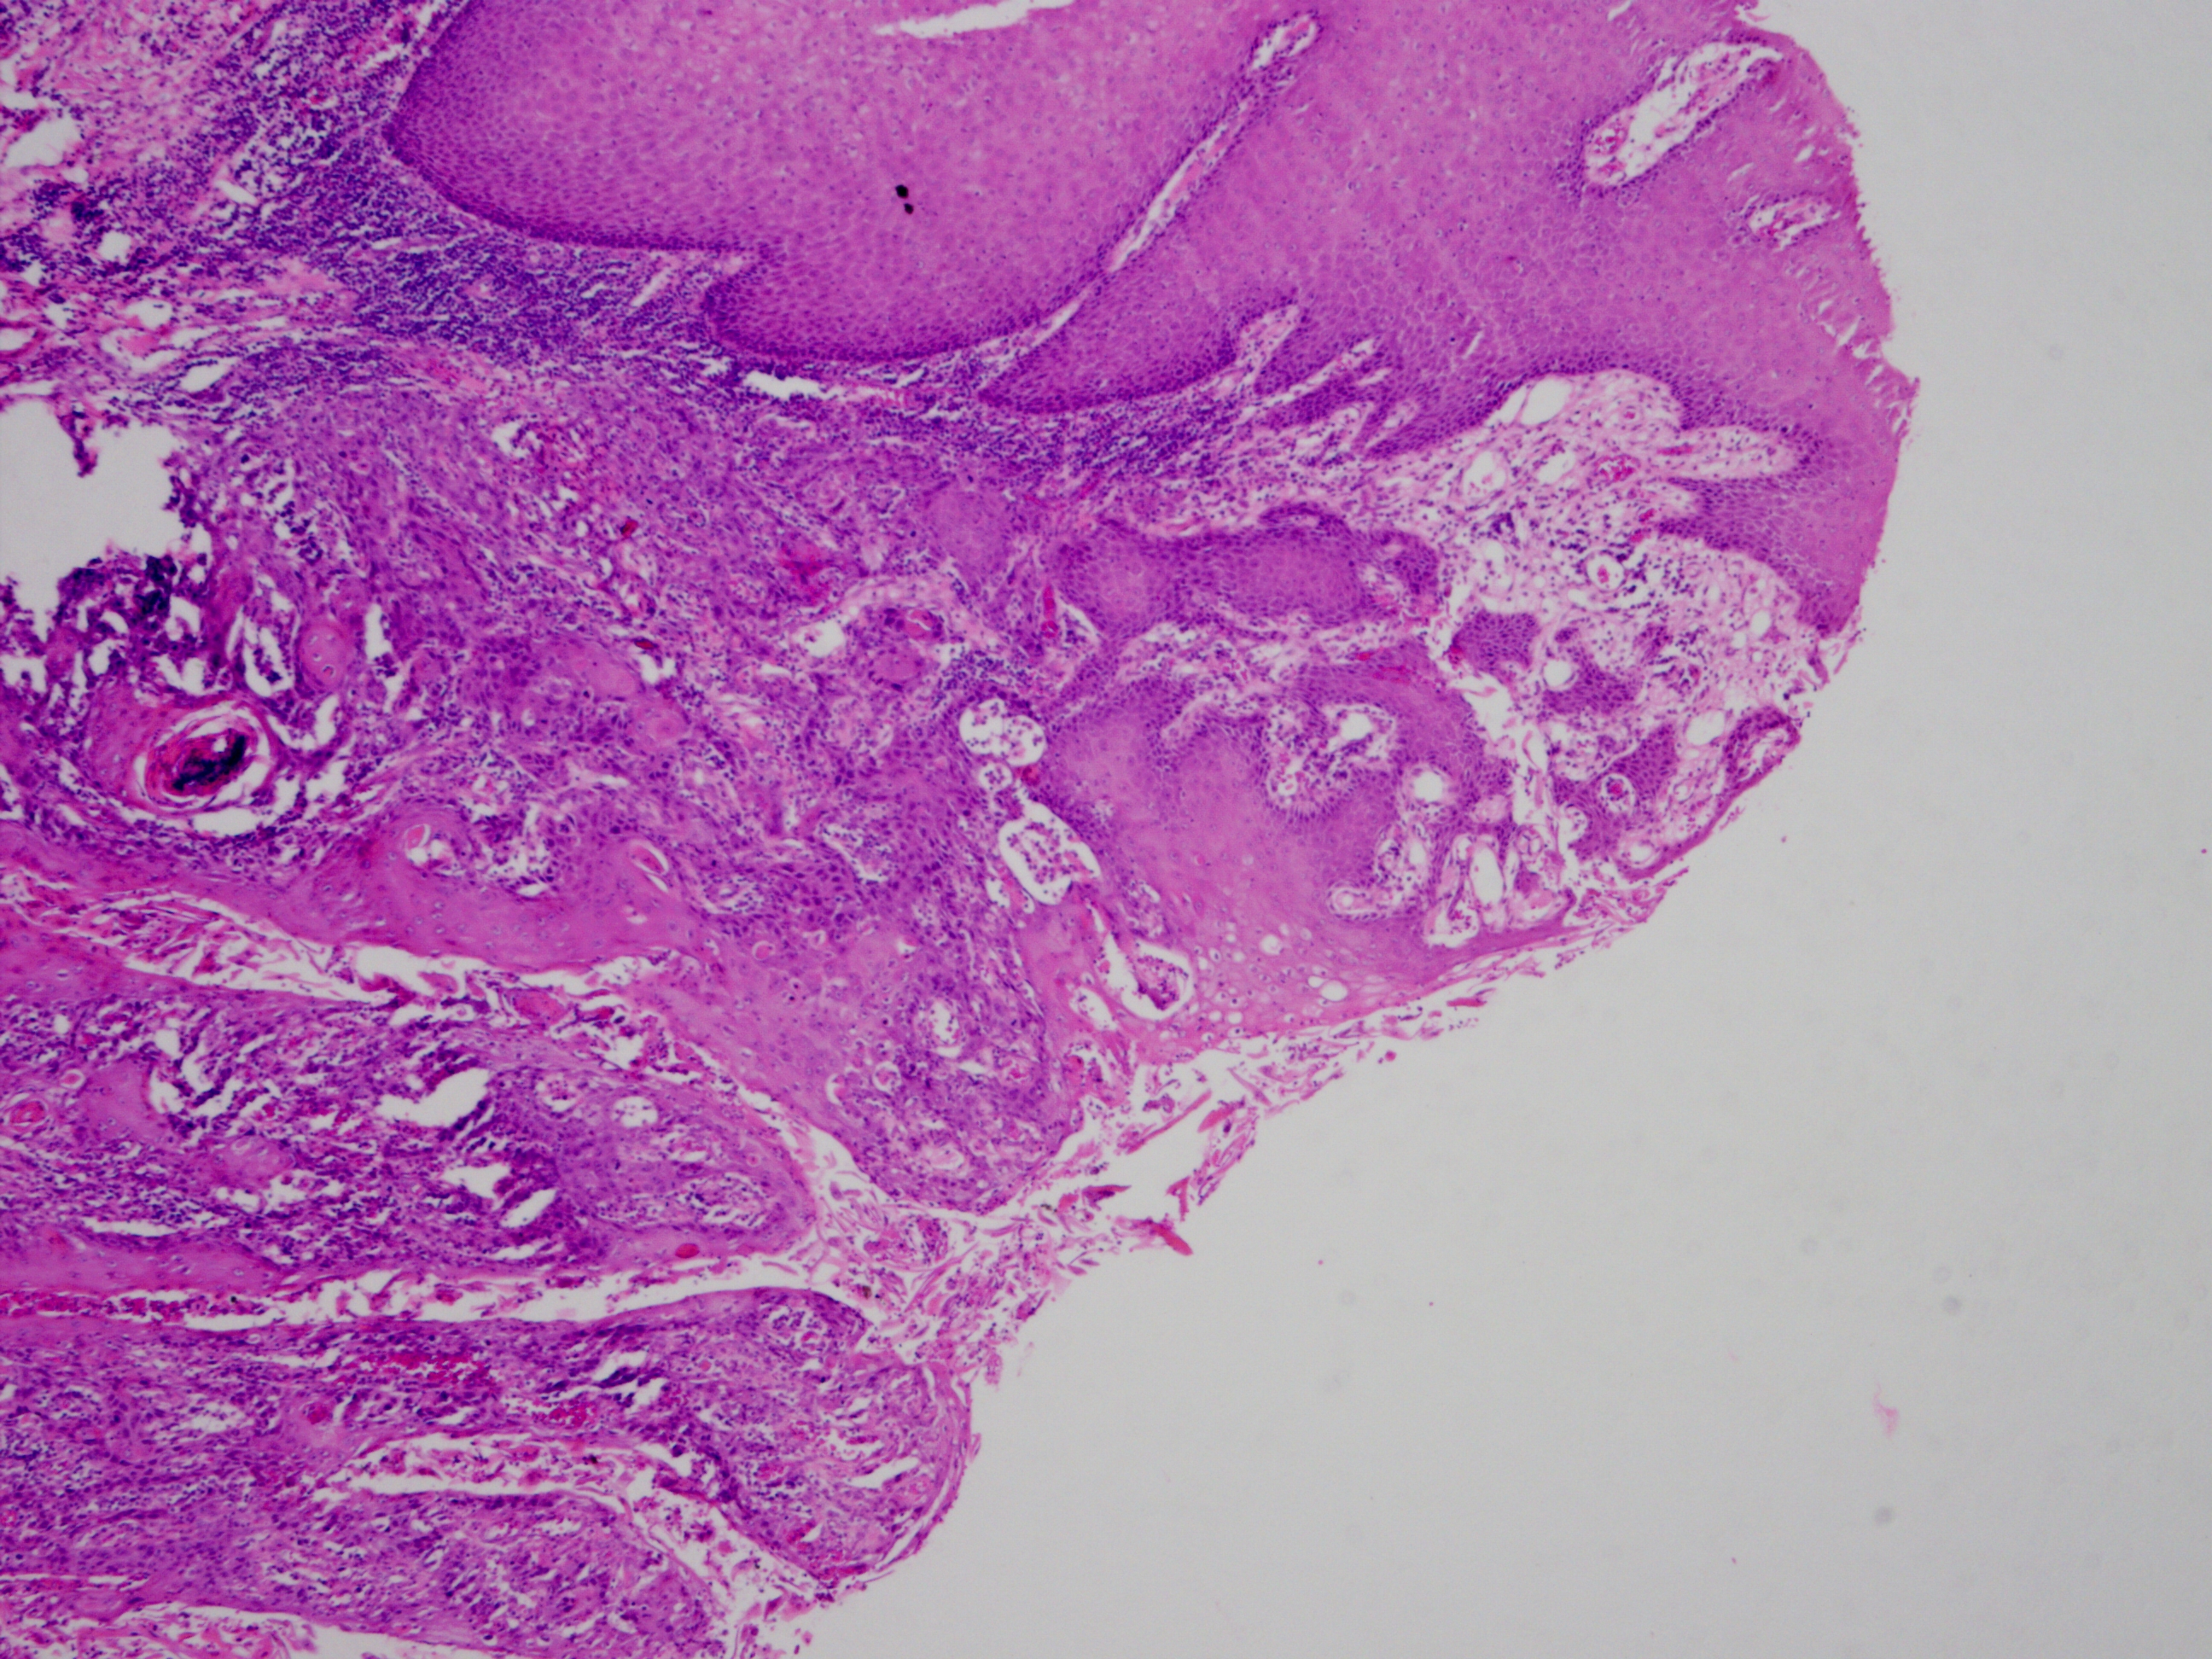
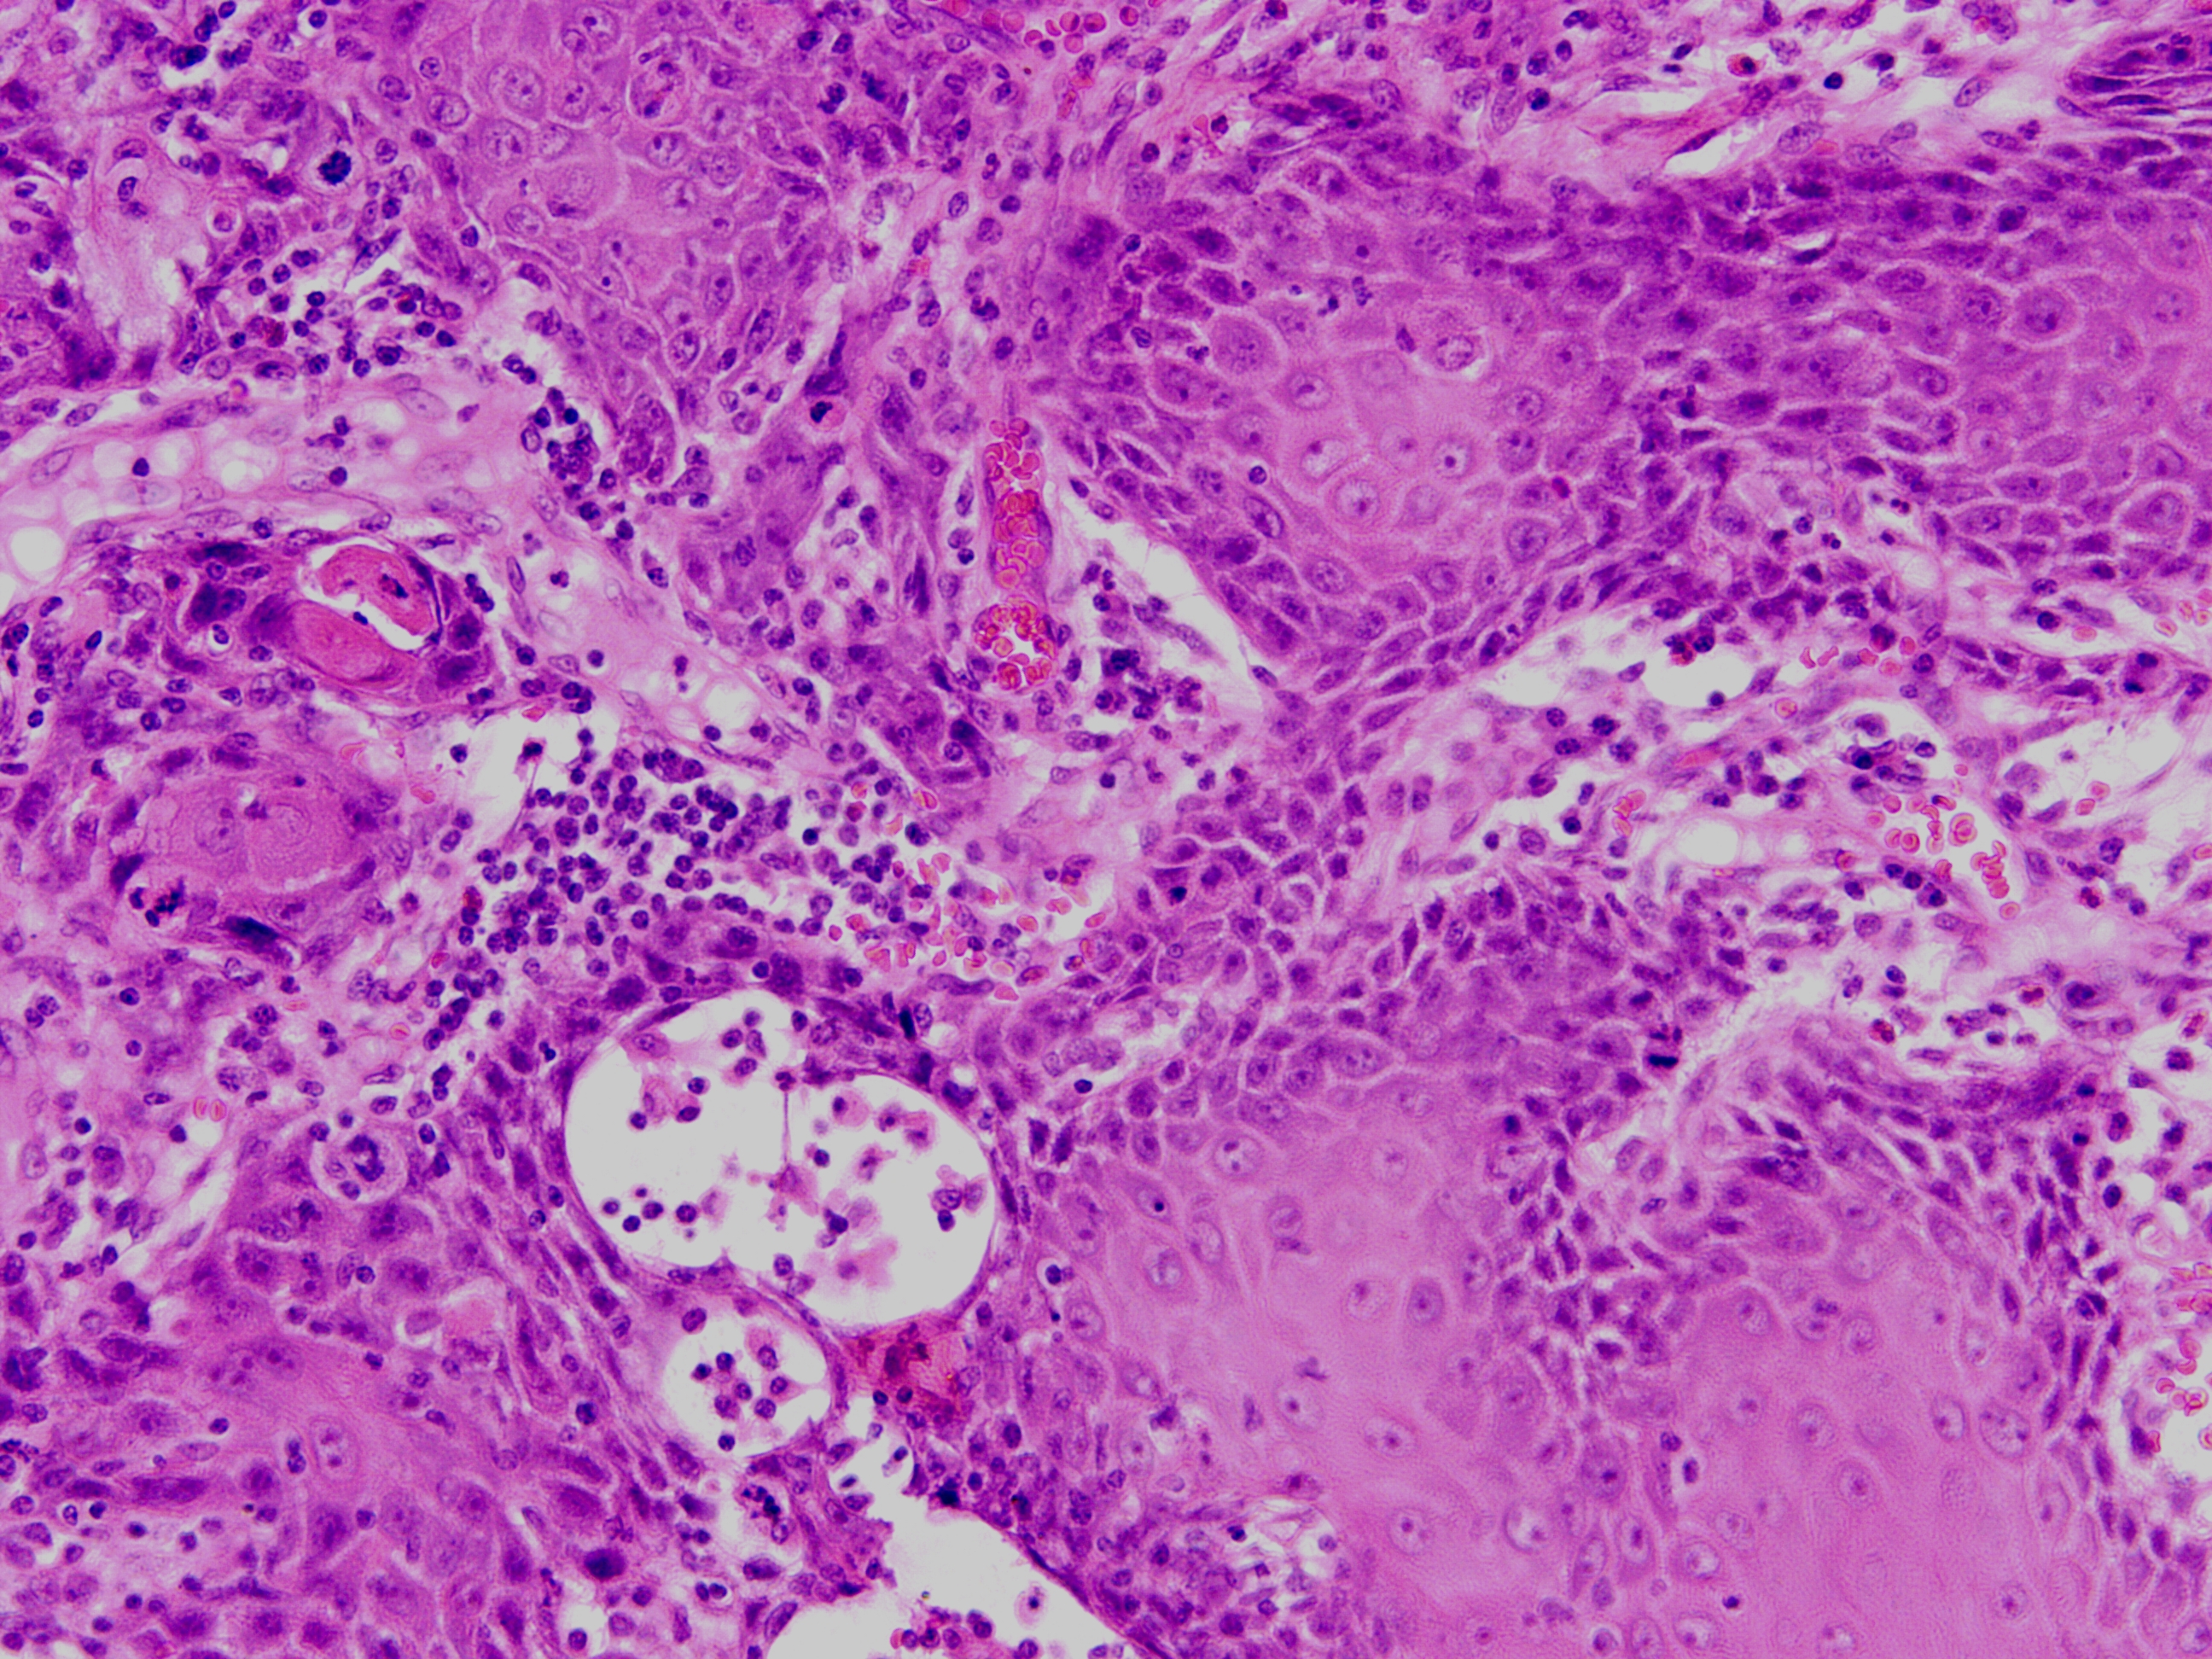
Formalin-fixed, paraffin-embedded tissue from the buccal mucosa, stained with H&E; two microscope photos from the tumor.
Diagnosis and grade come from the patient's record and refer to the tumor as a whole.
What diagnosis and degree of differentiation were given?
Squamous cell carcinoma (SCC), moderately differentiated.